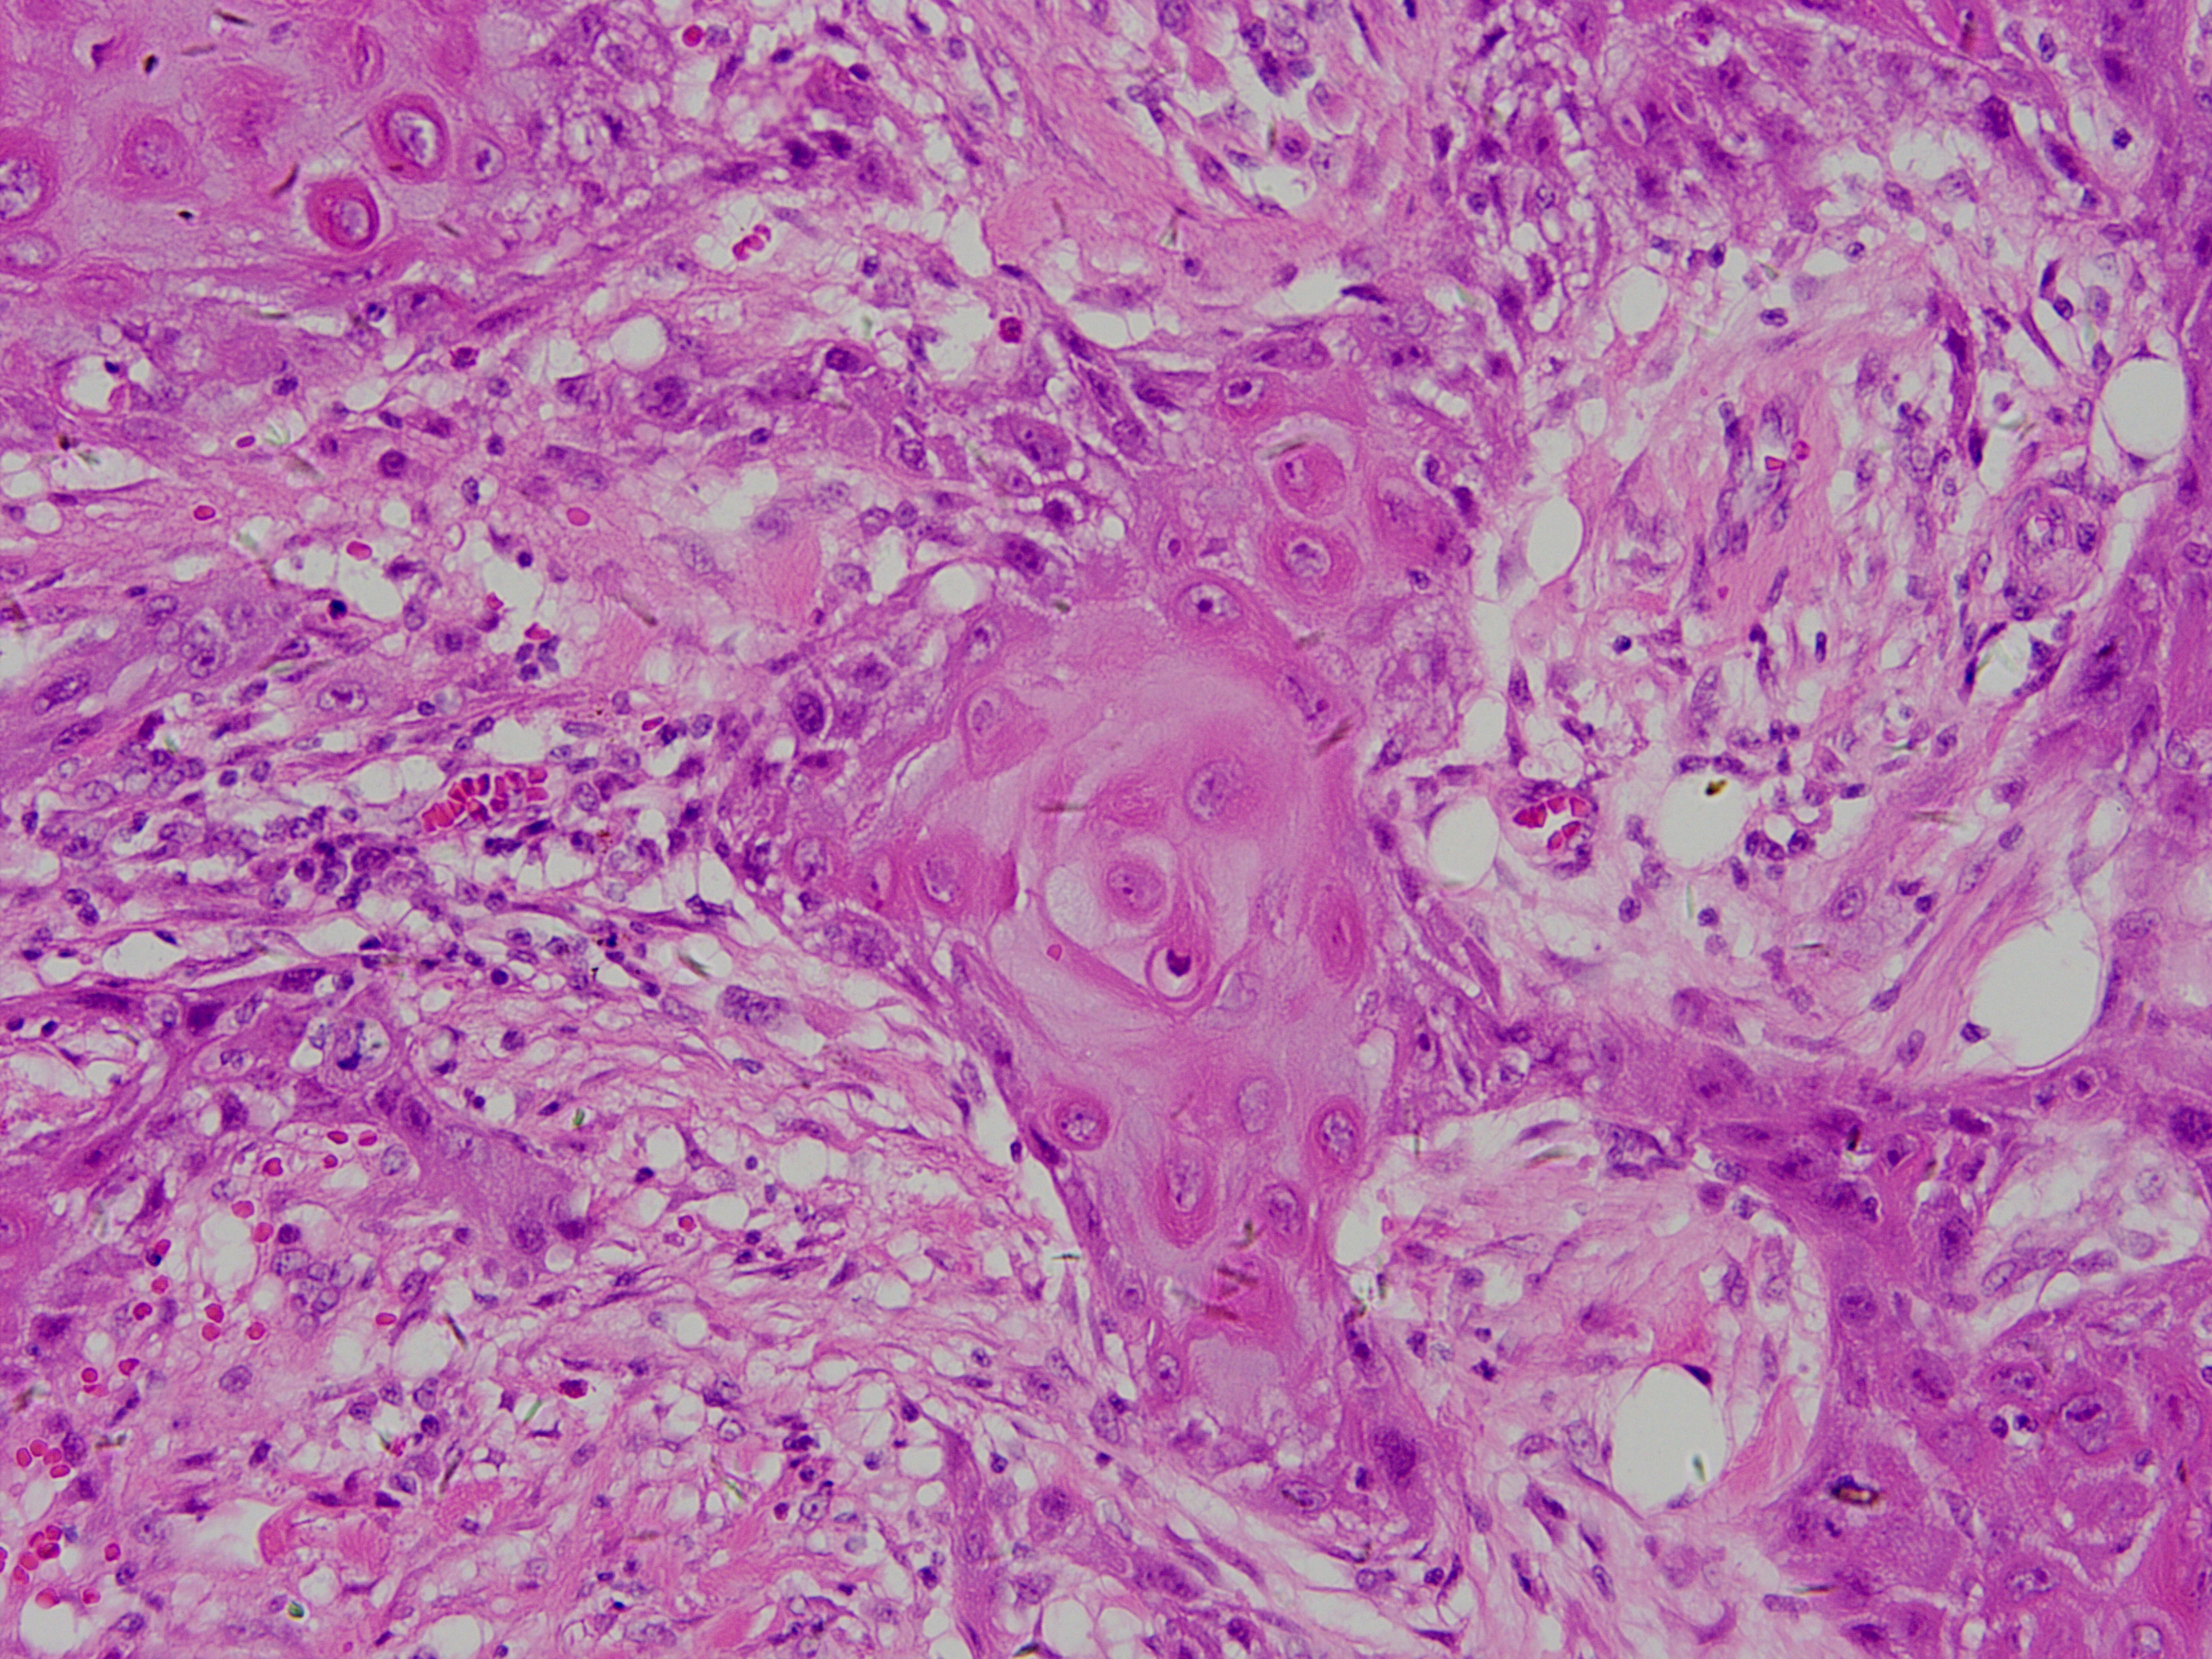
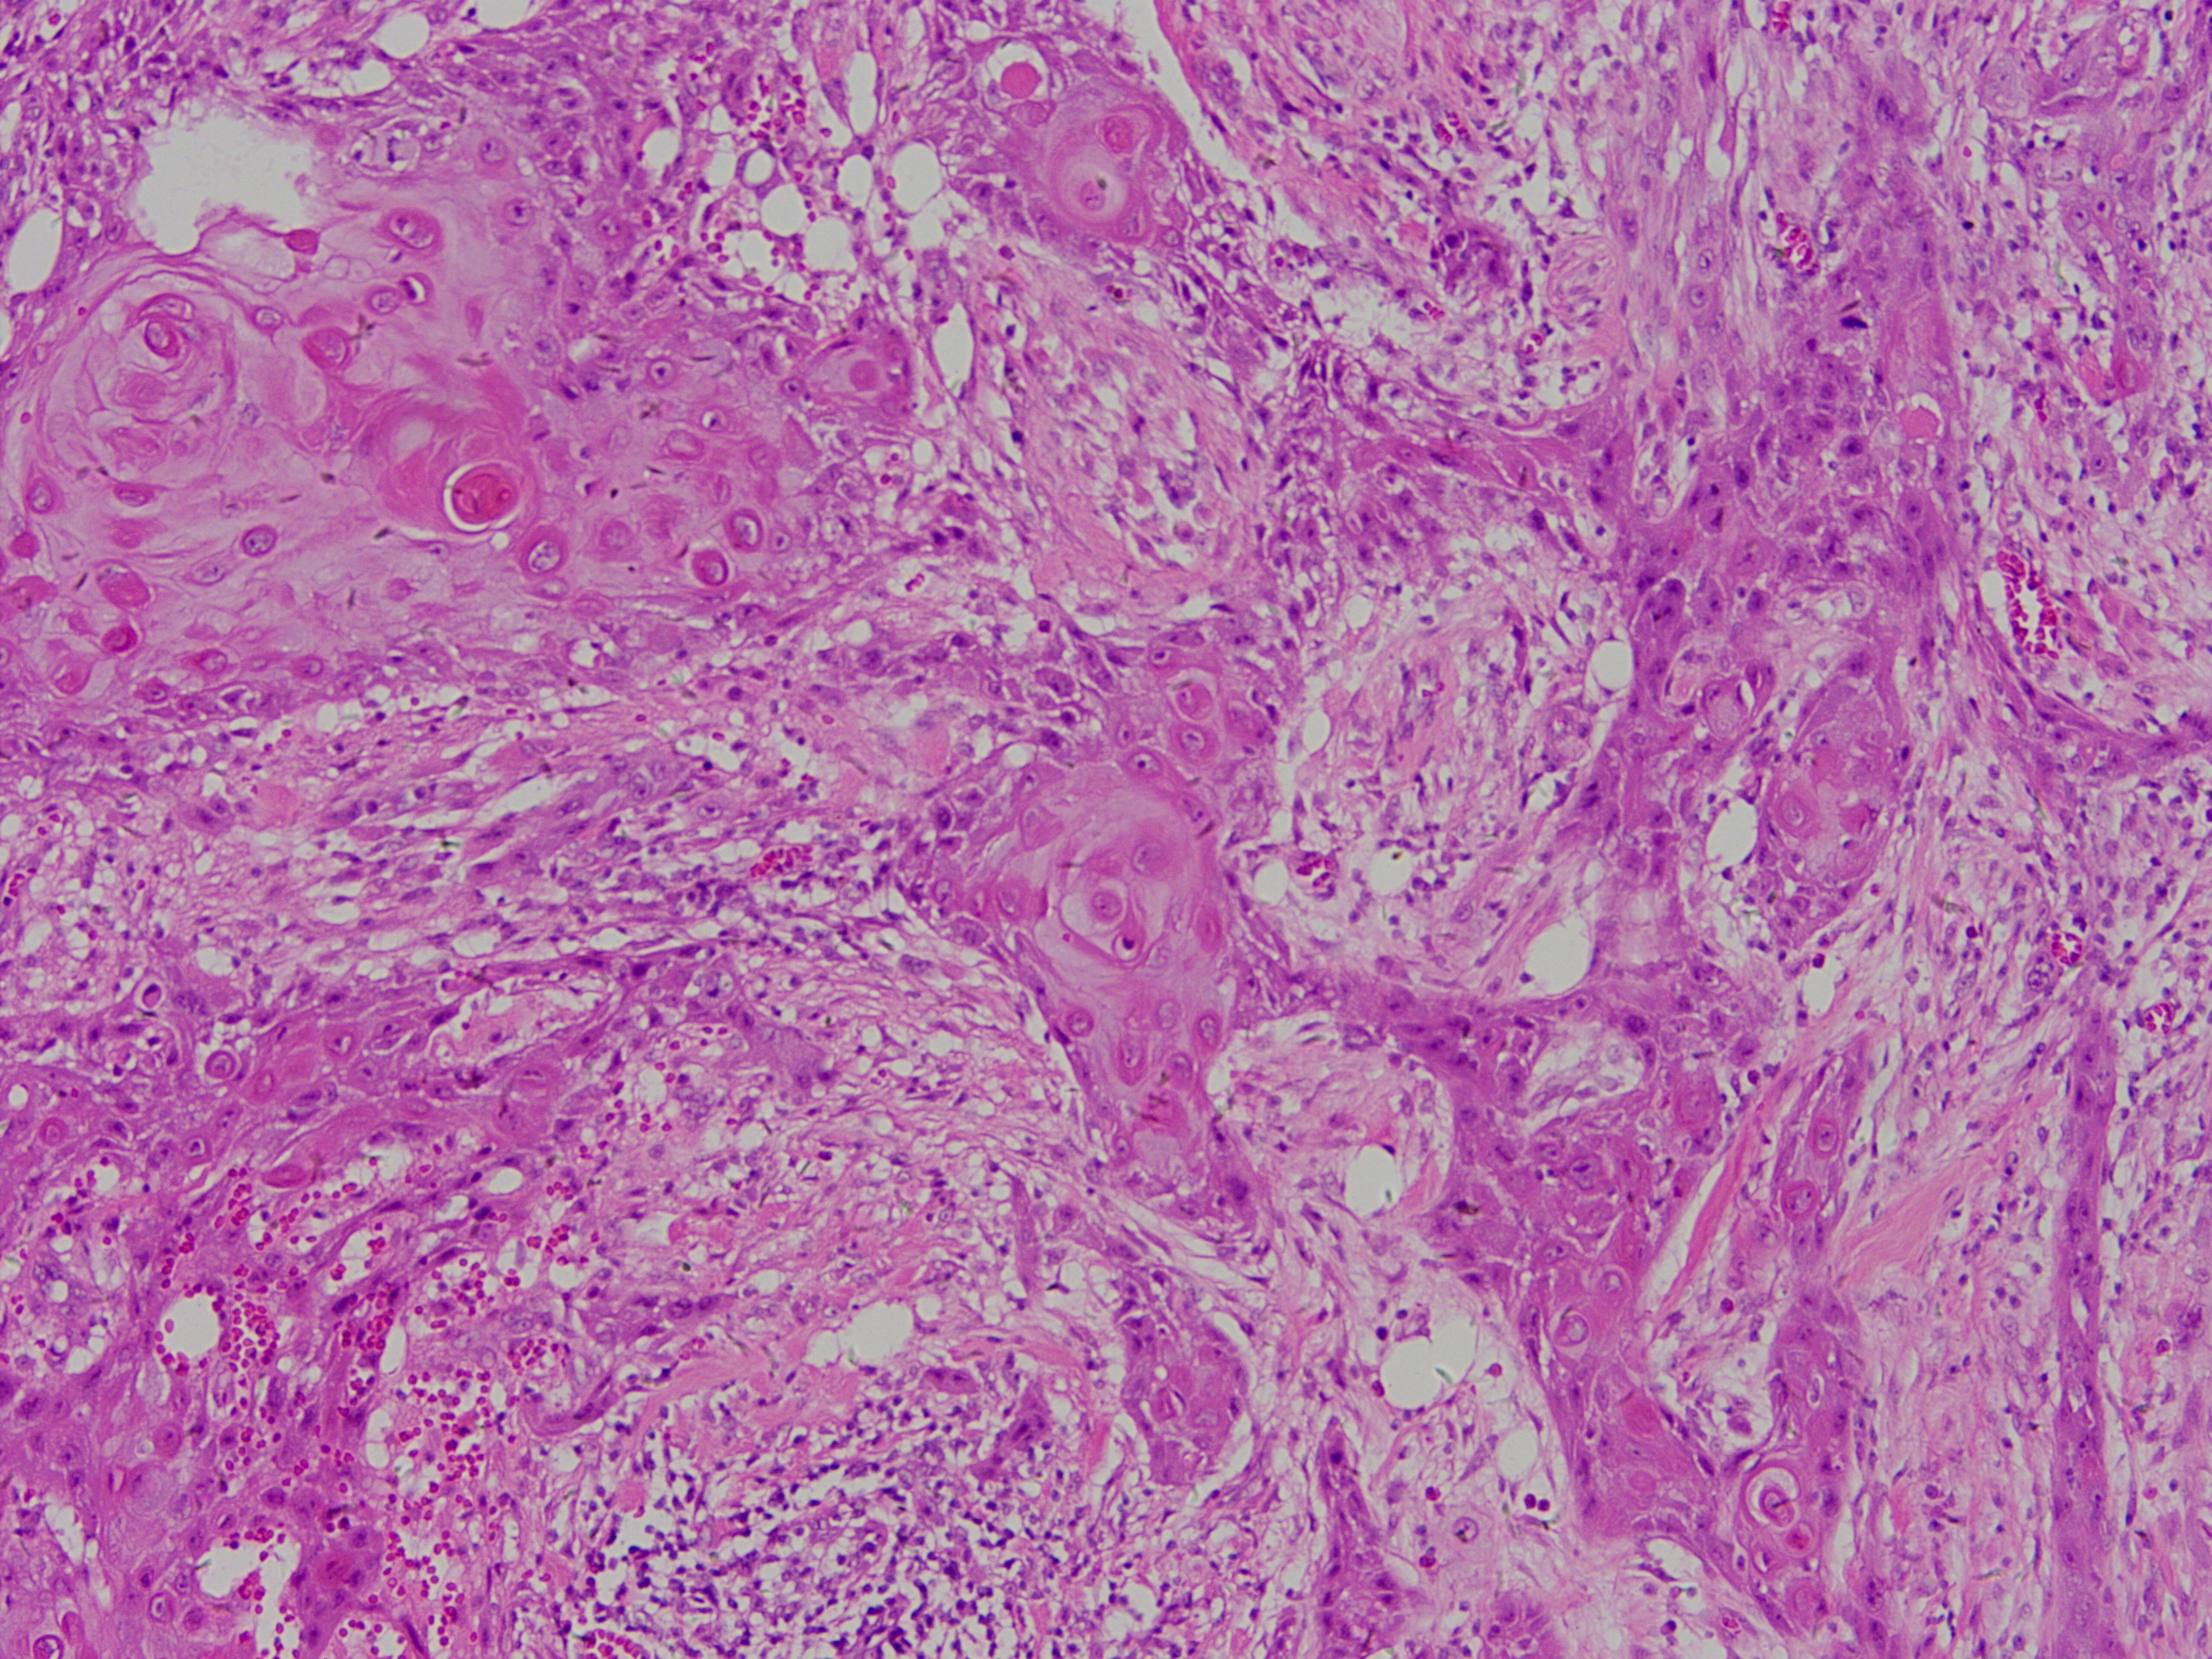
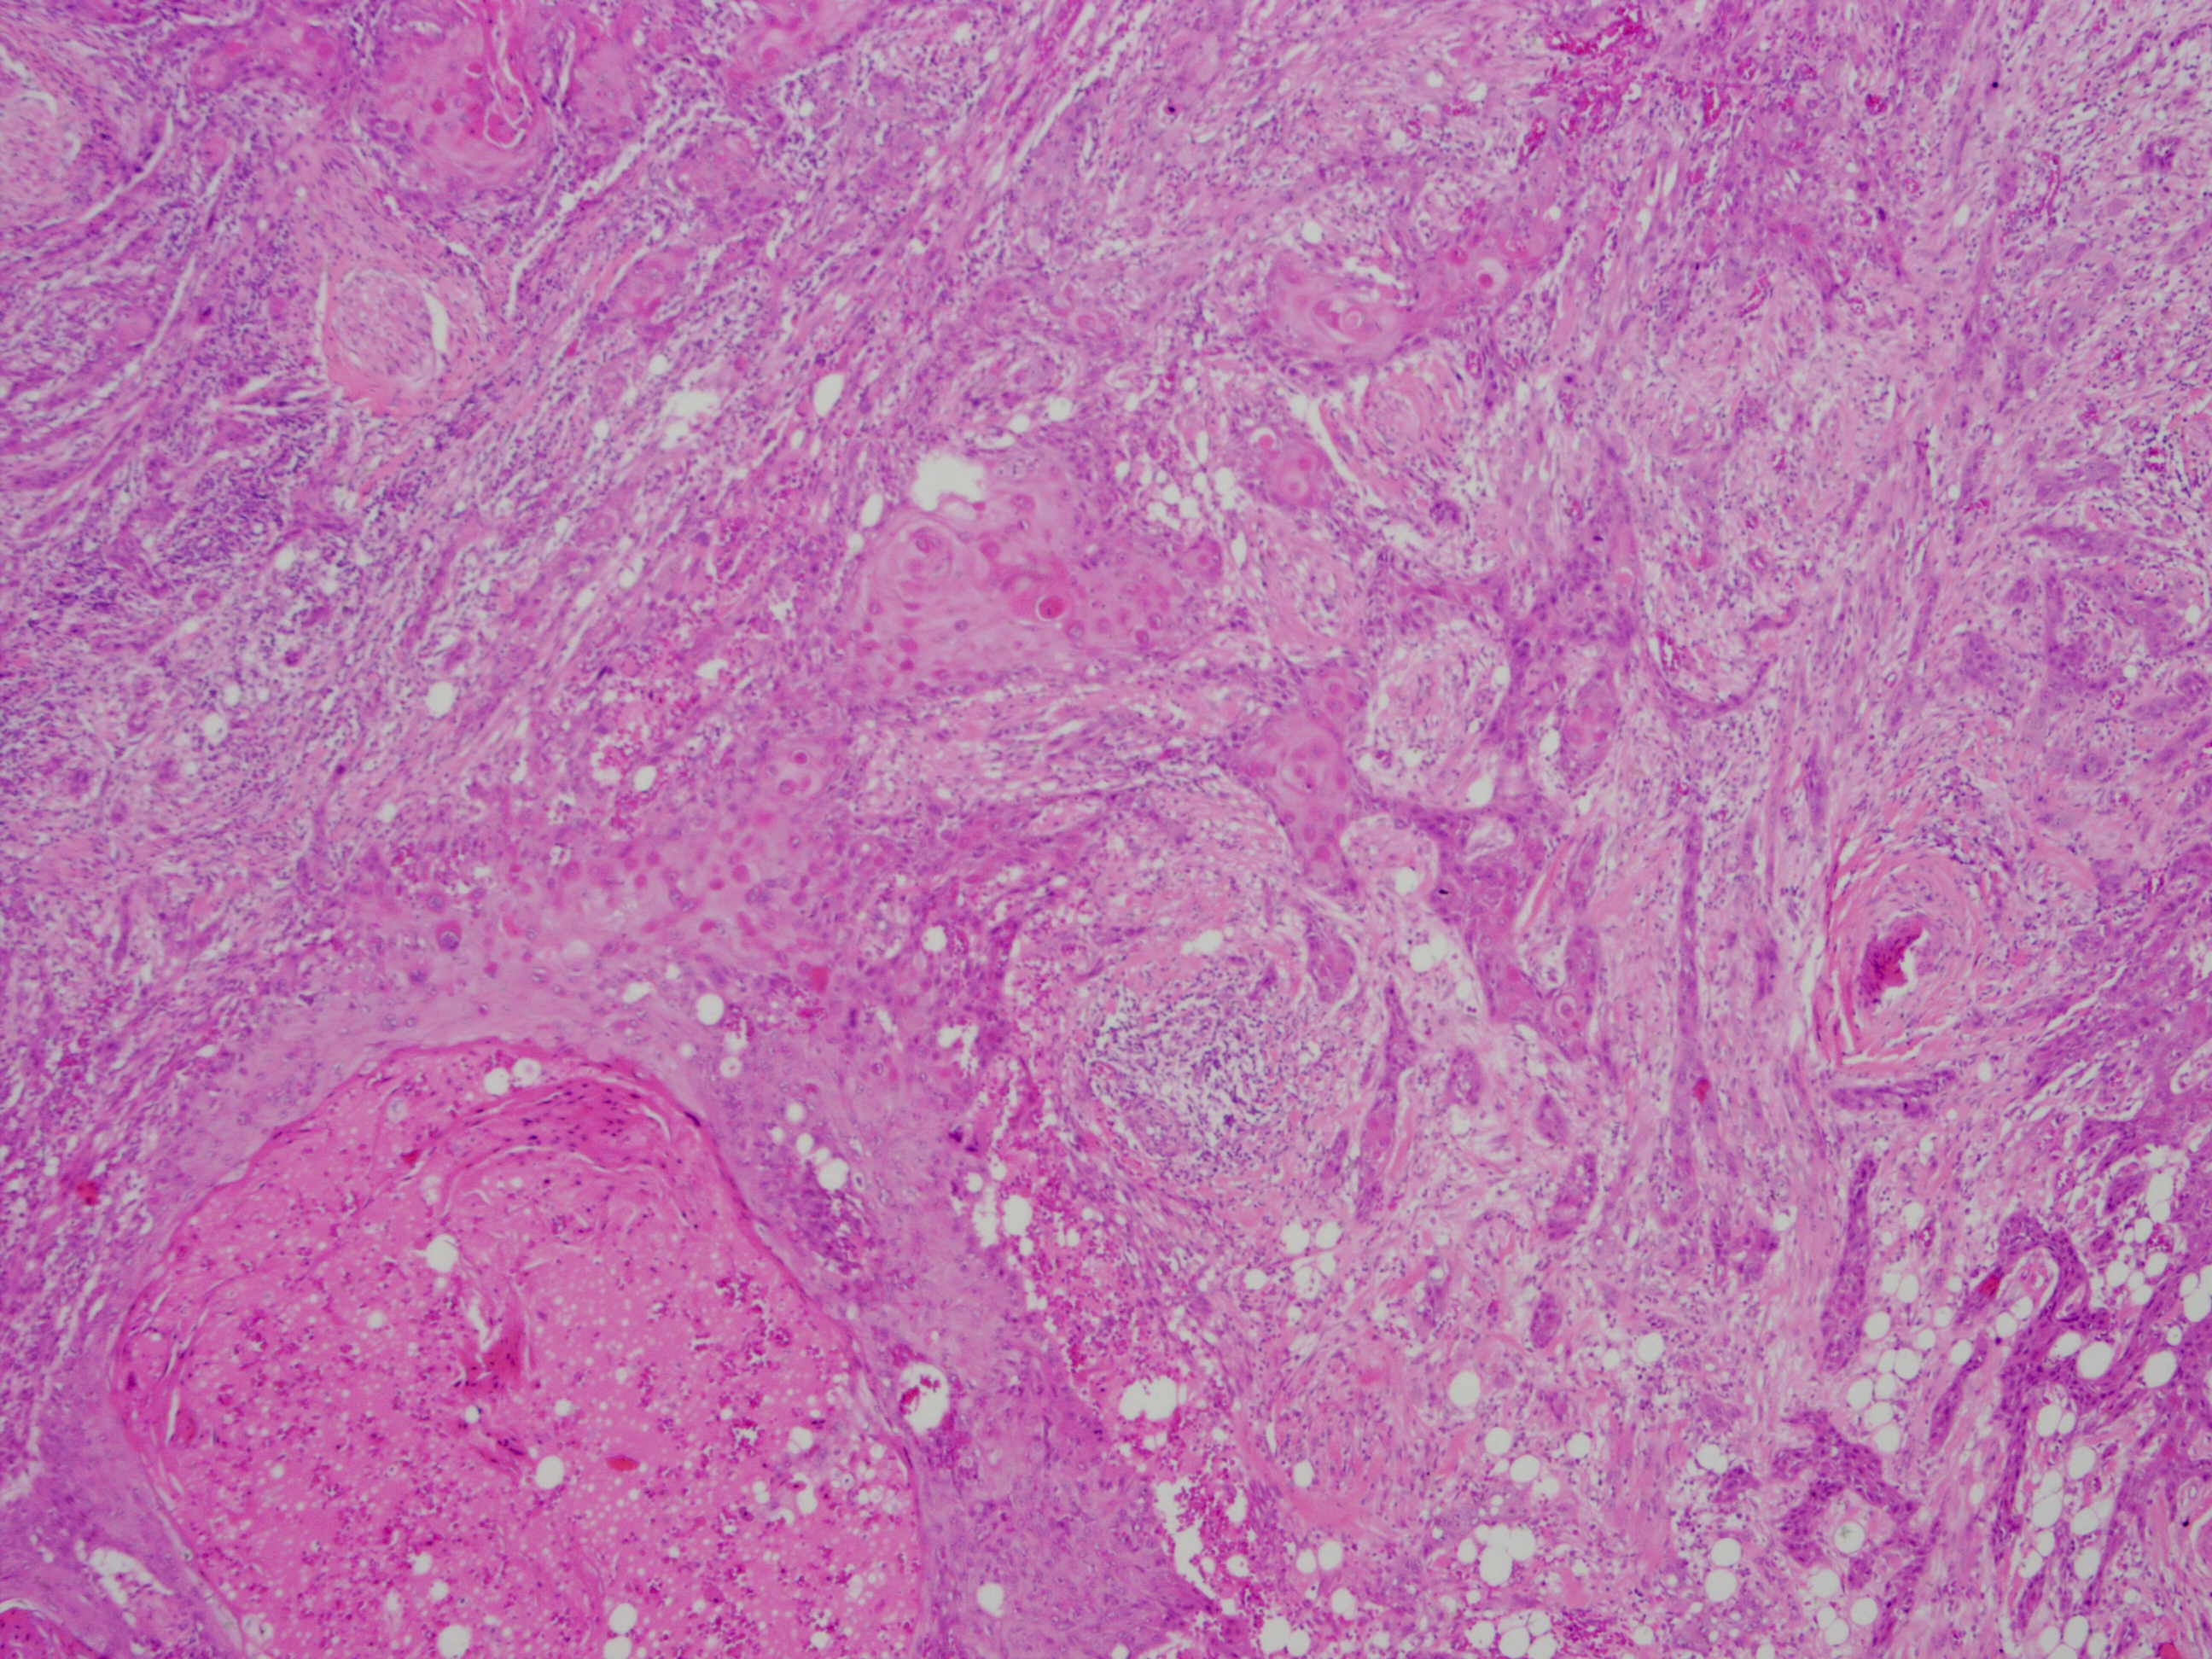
H&E section from the tongue showing the core of the tumor using 20x, 10x and 4x objectives, in that order.
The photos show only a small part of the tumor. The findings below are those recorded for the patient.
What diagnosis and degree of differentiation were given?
Oral squamous cell carcinoma, poorly differentiated.
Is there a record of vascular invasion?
No, none was recorded.
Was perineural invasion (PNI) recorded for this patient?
No, none was recorded.
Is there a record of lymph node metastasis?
Yes, this was recorded.
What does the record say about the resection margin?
Clear of tumor.